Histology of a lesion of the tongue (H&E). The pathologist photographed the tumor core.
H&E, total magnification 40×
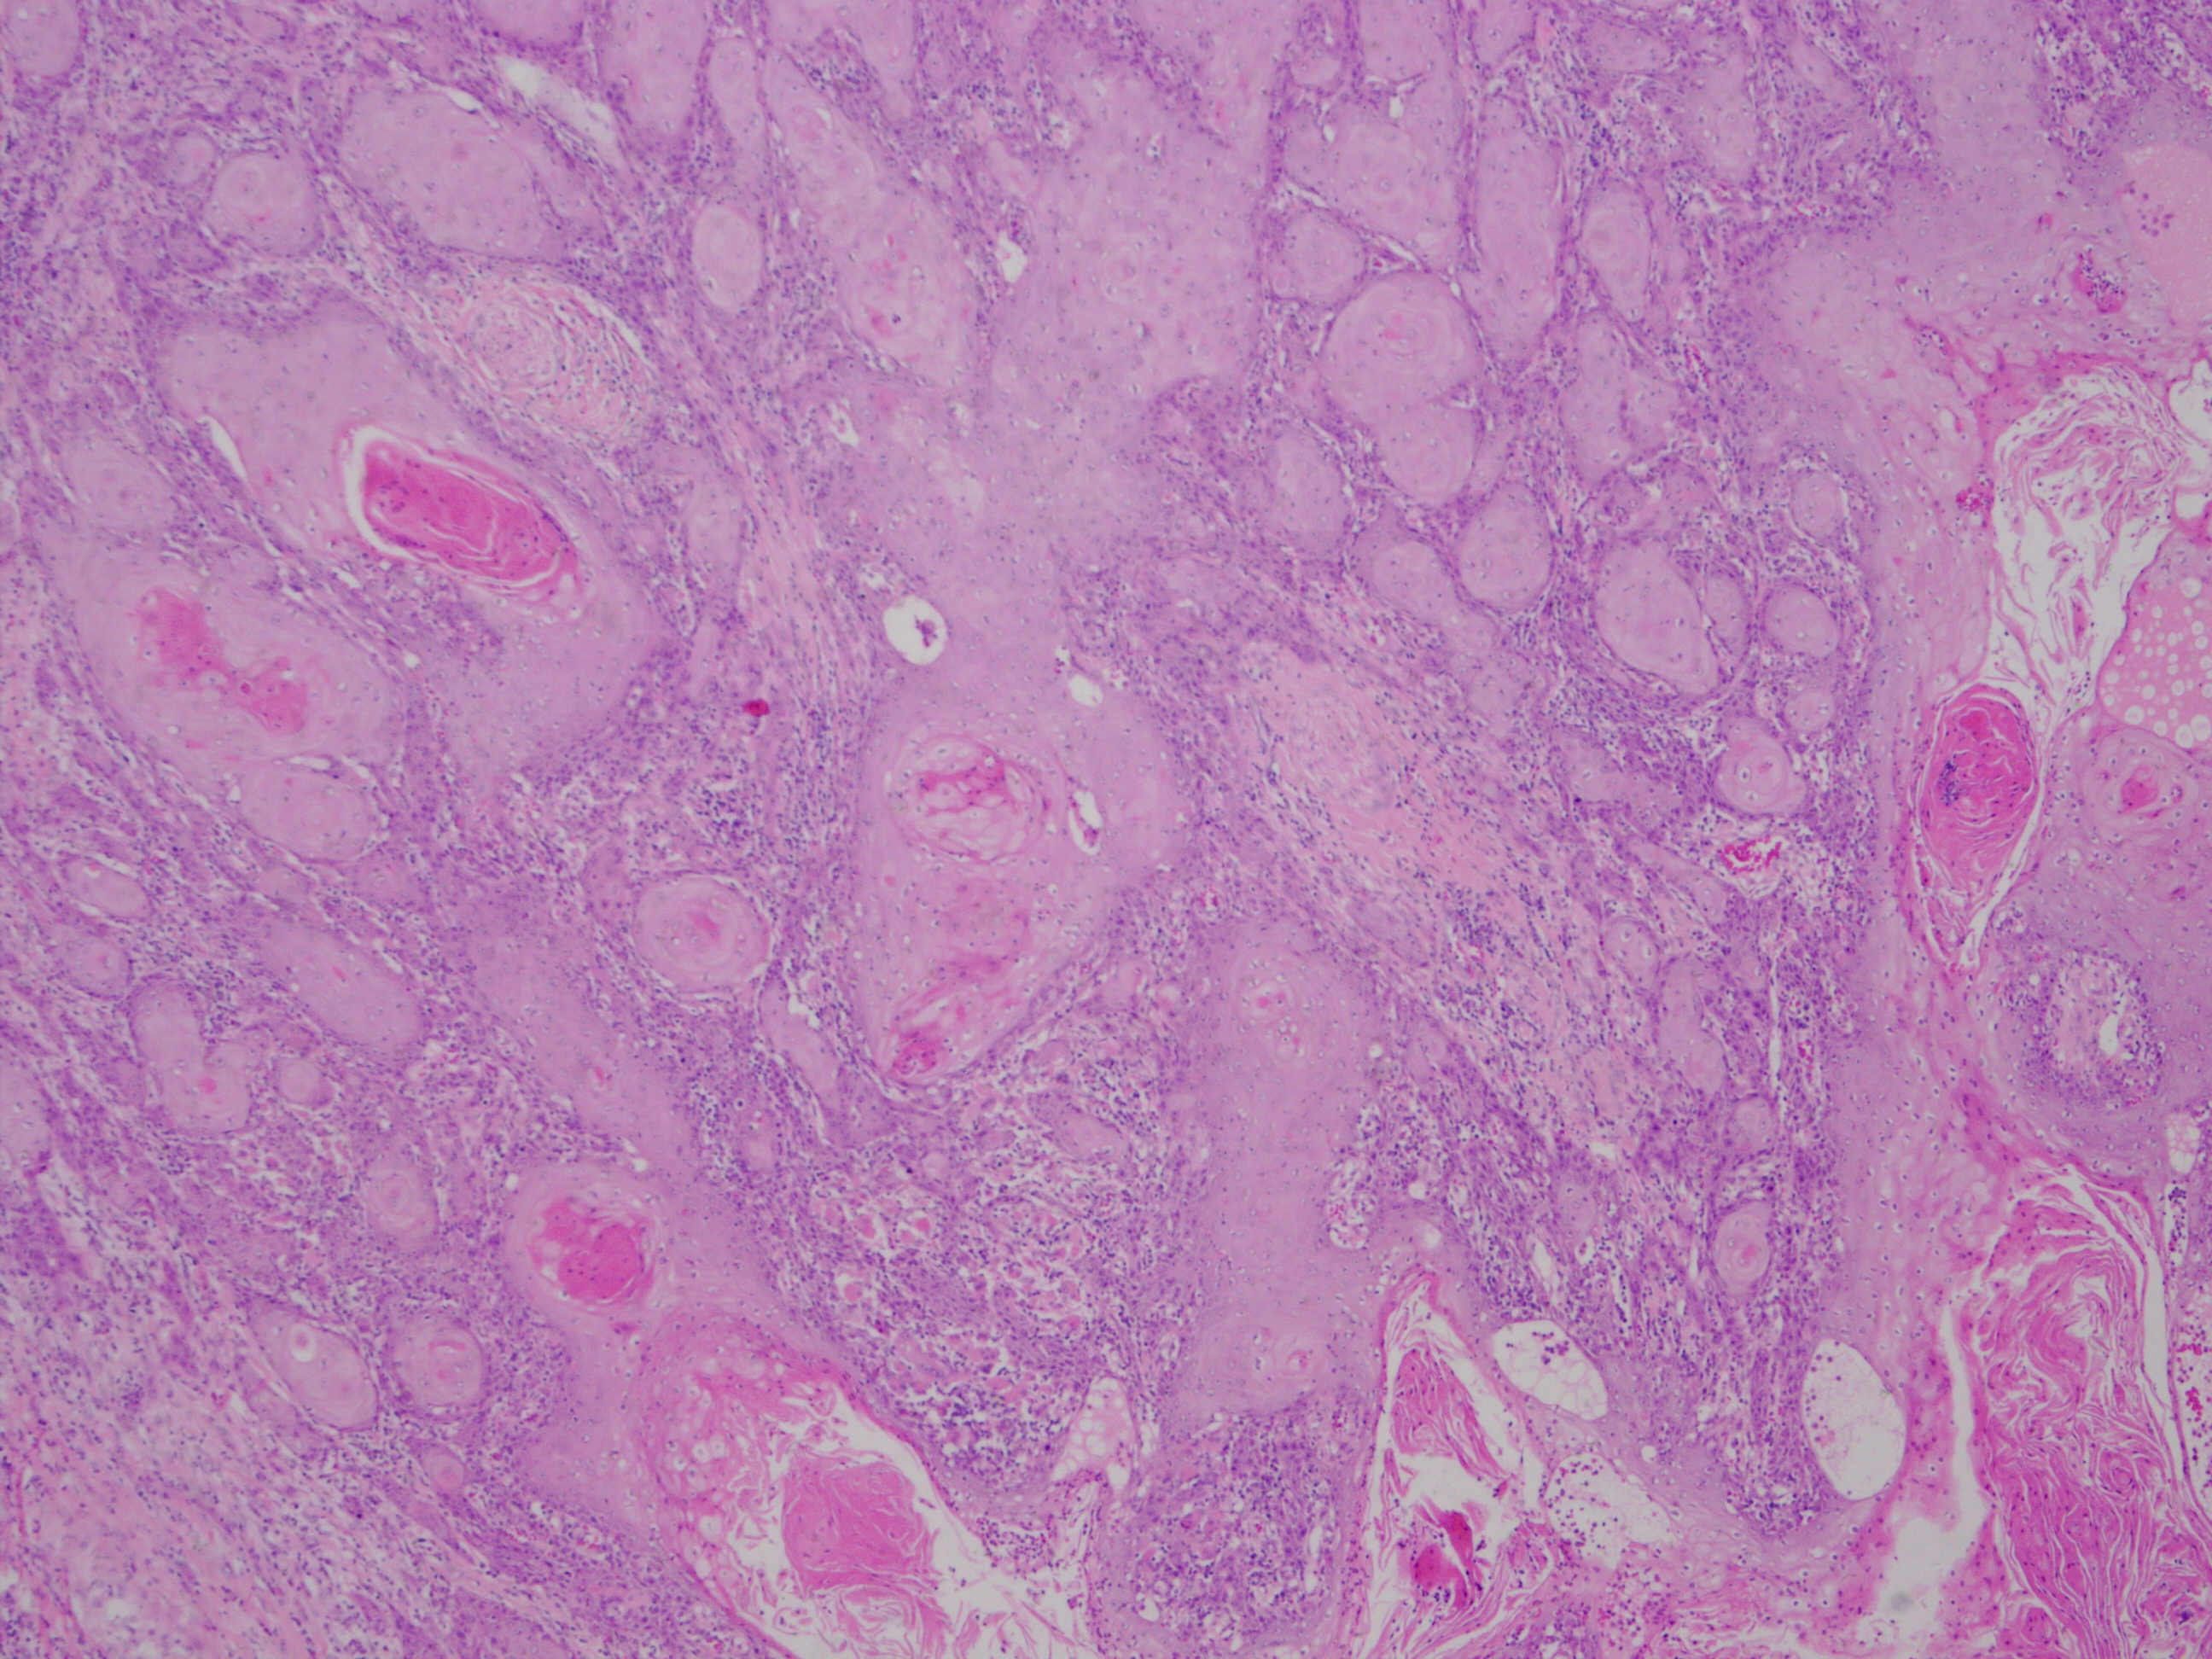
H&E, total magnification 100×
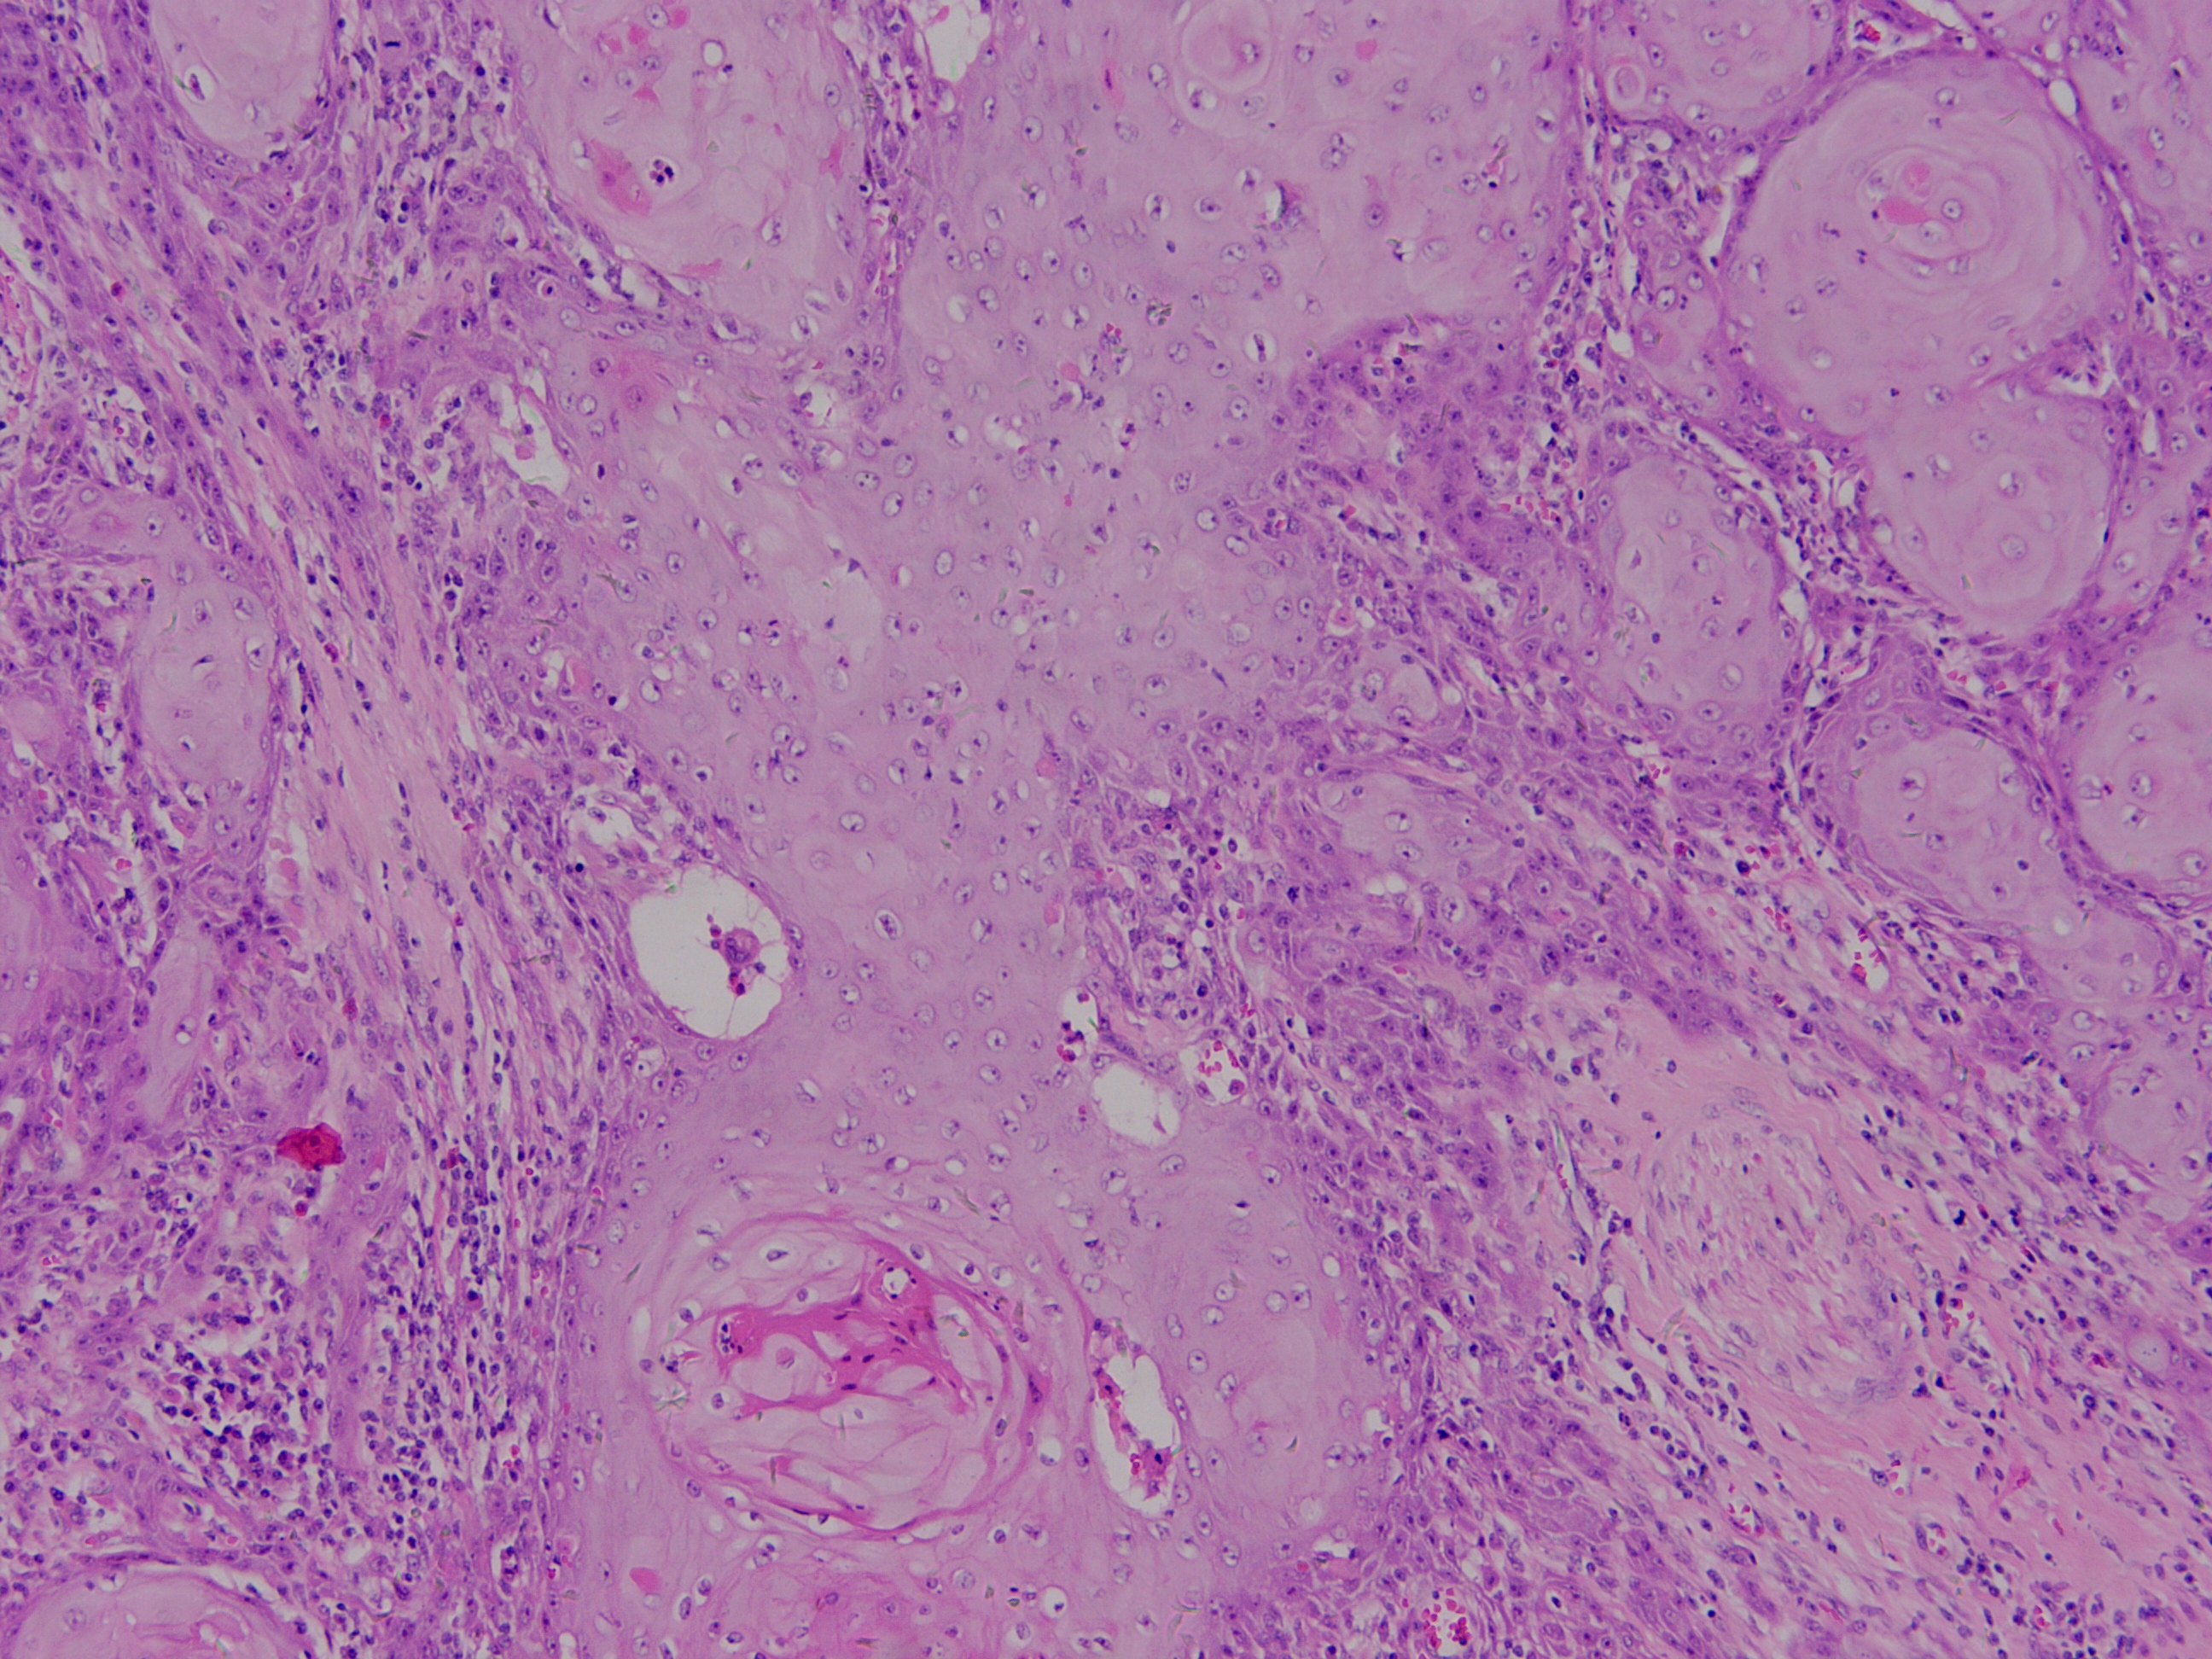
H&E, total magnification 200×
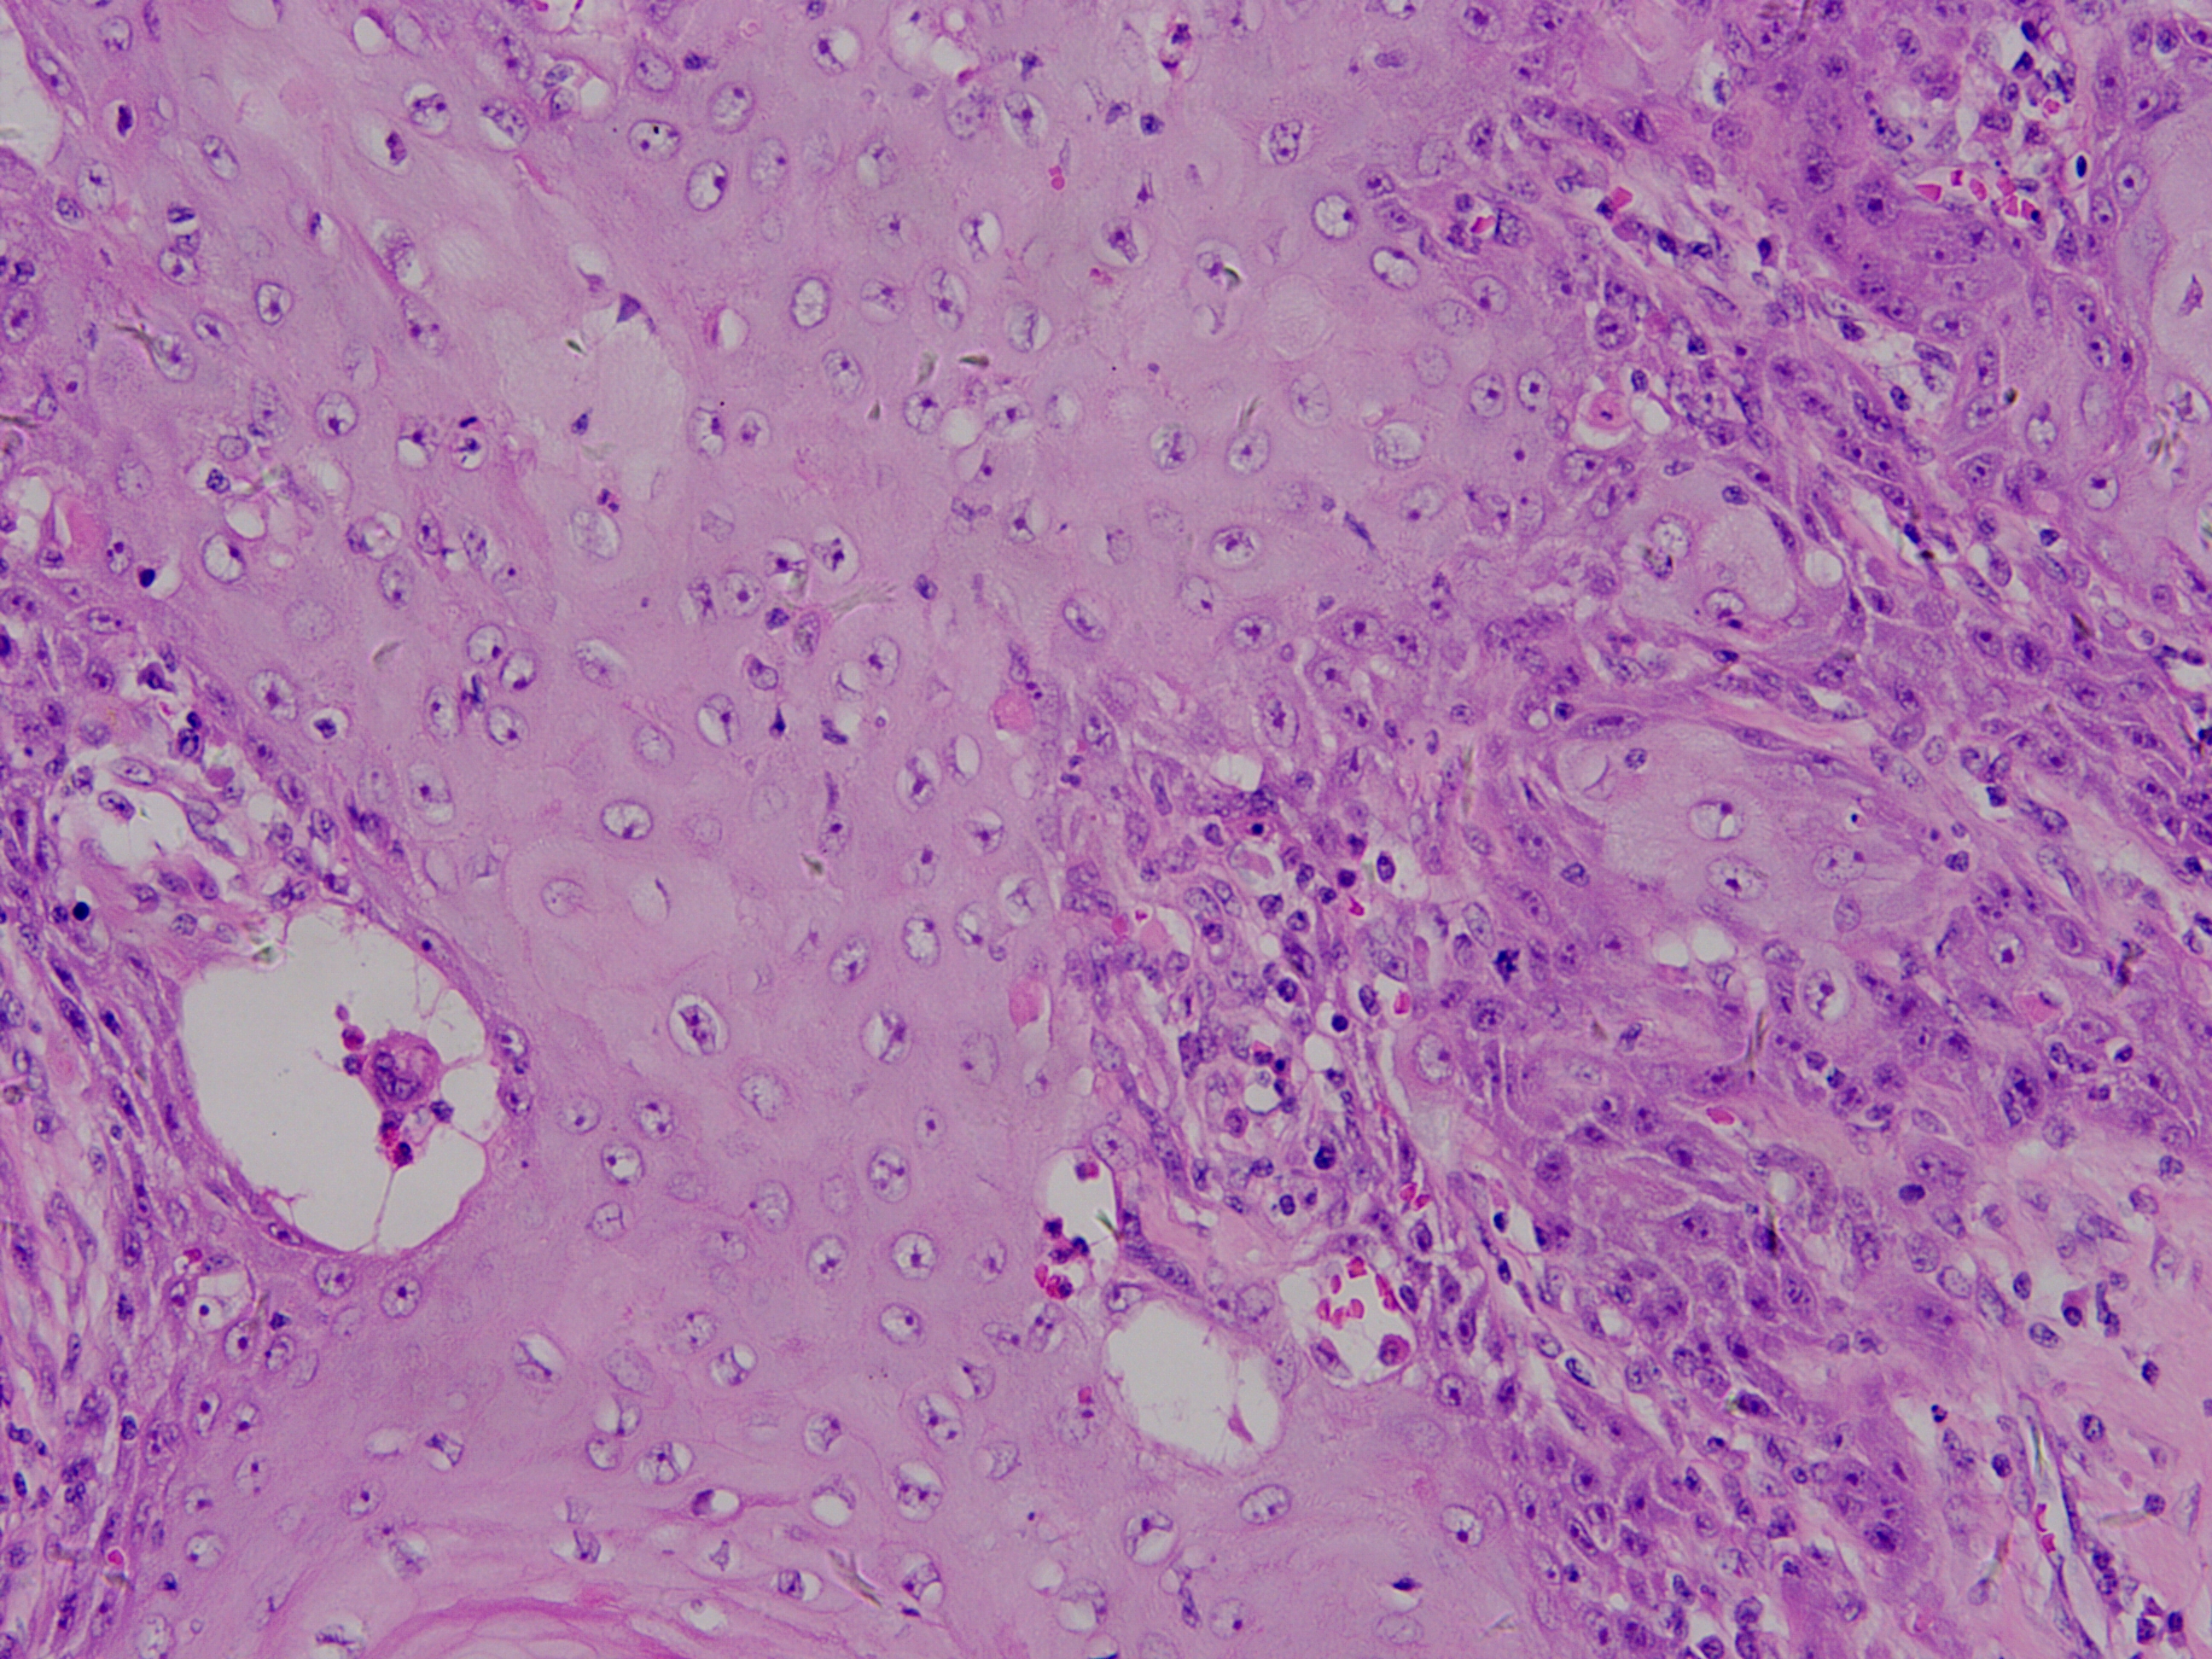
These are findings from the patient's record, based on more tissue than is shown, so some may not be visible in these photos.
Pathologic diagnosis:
Well differentiated squamous cell carcinoma (G1).
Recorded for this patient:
The record shows no vascular invasion, perineural invasion (PNI) or metastasis to head and neck lymph nodes. The resection margin was recorded as negative.